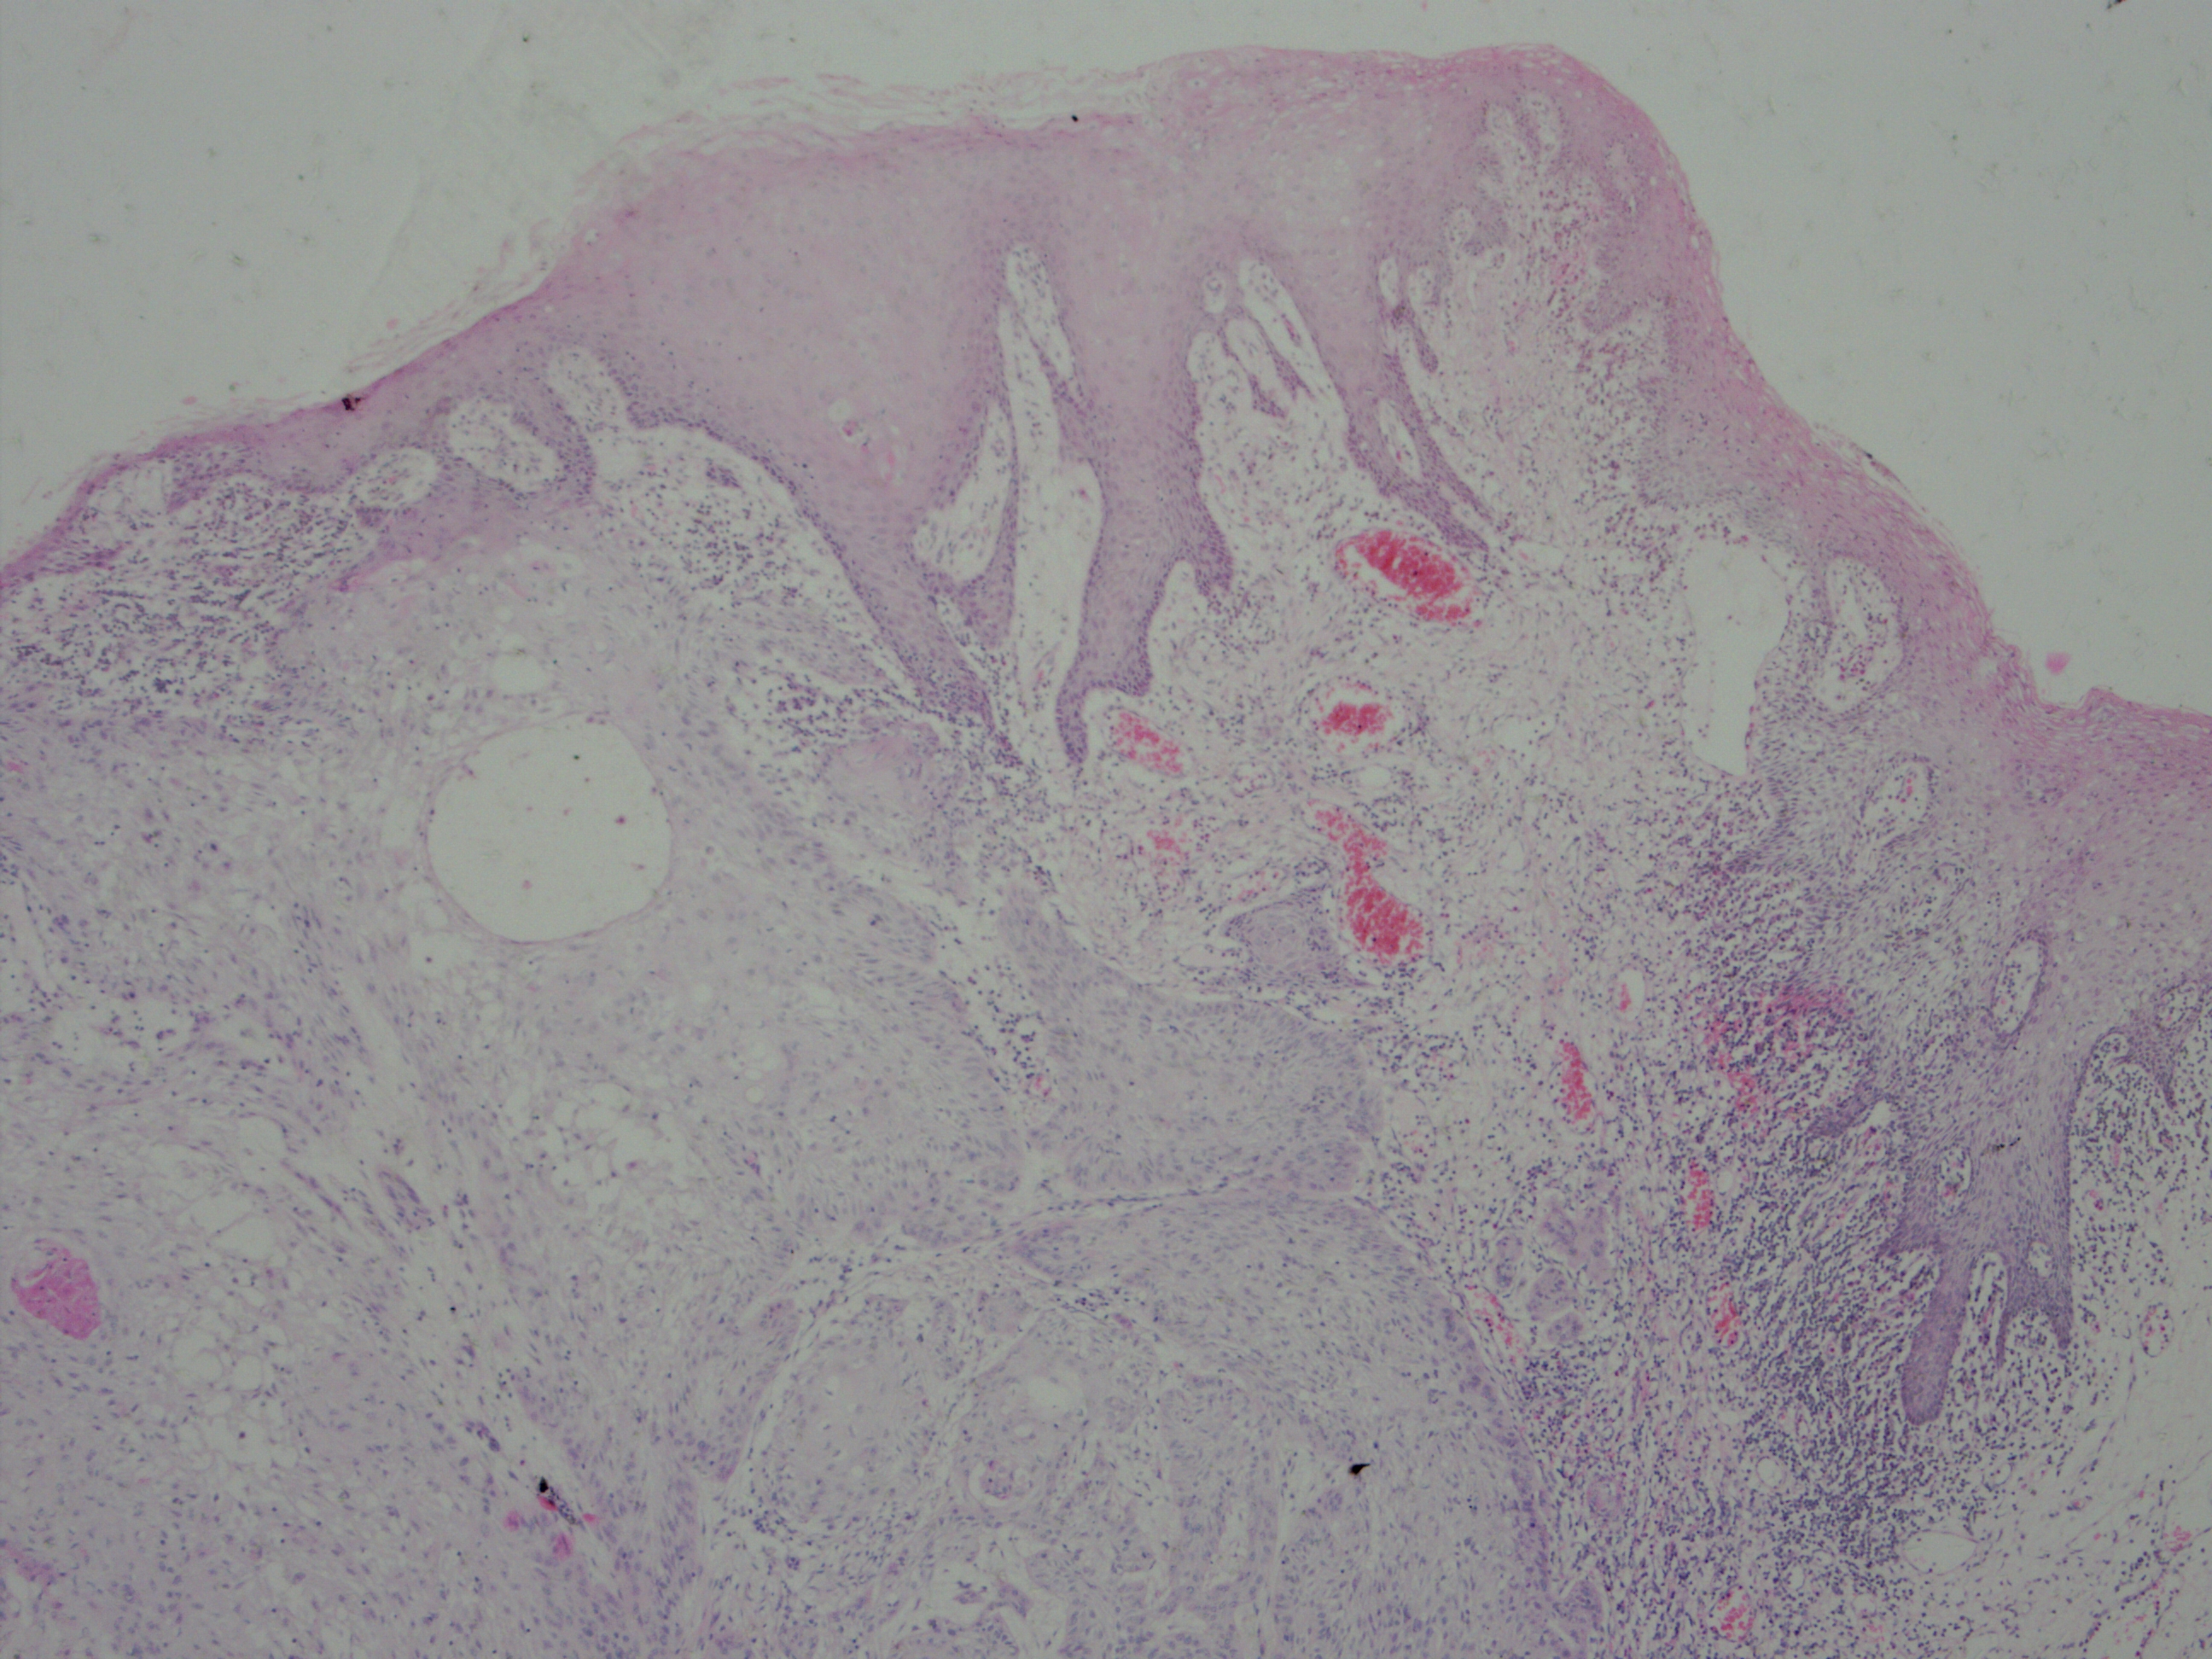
Image 1: H&E stain, original magnification ×40.
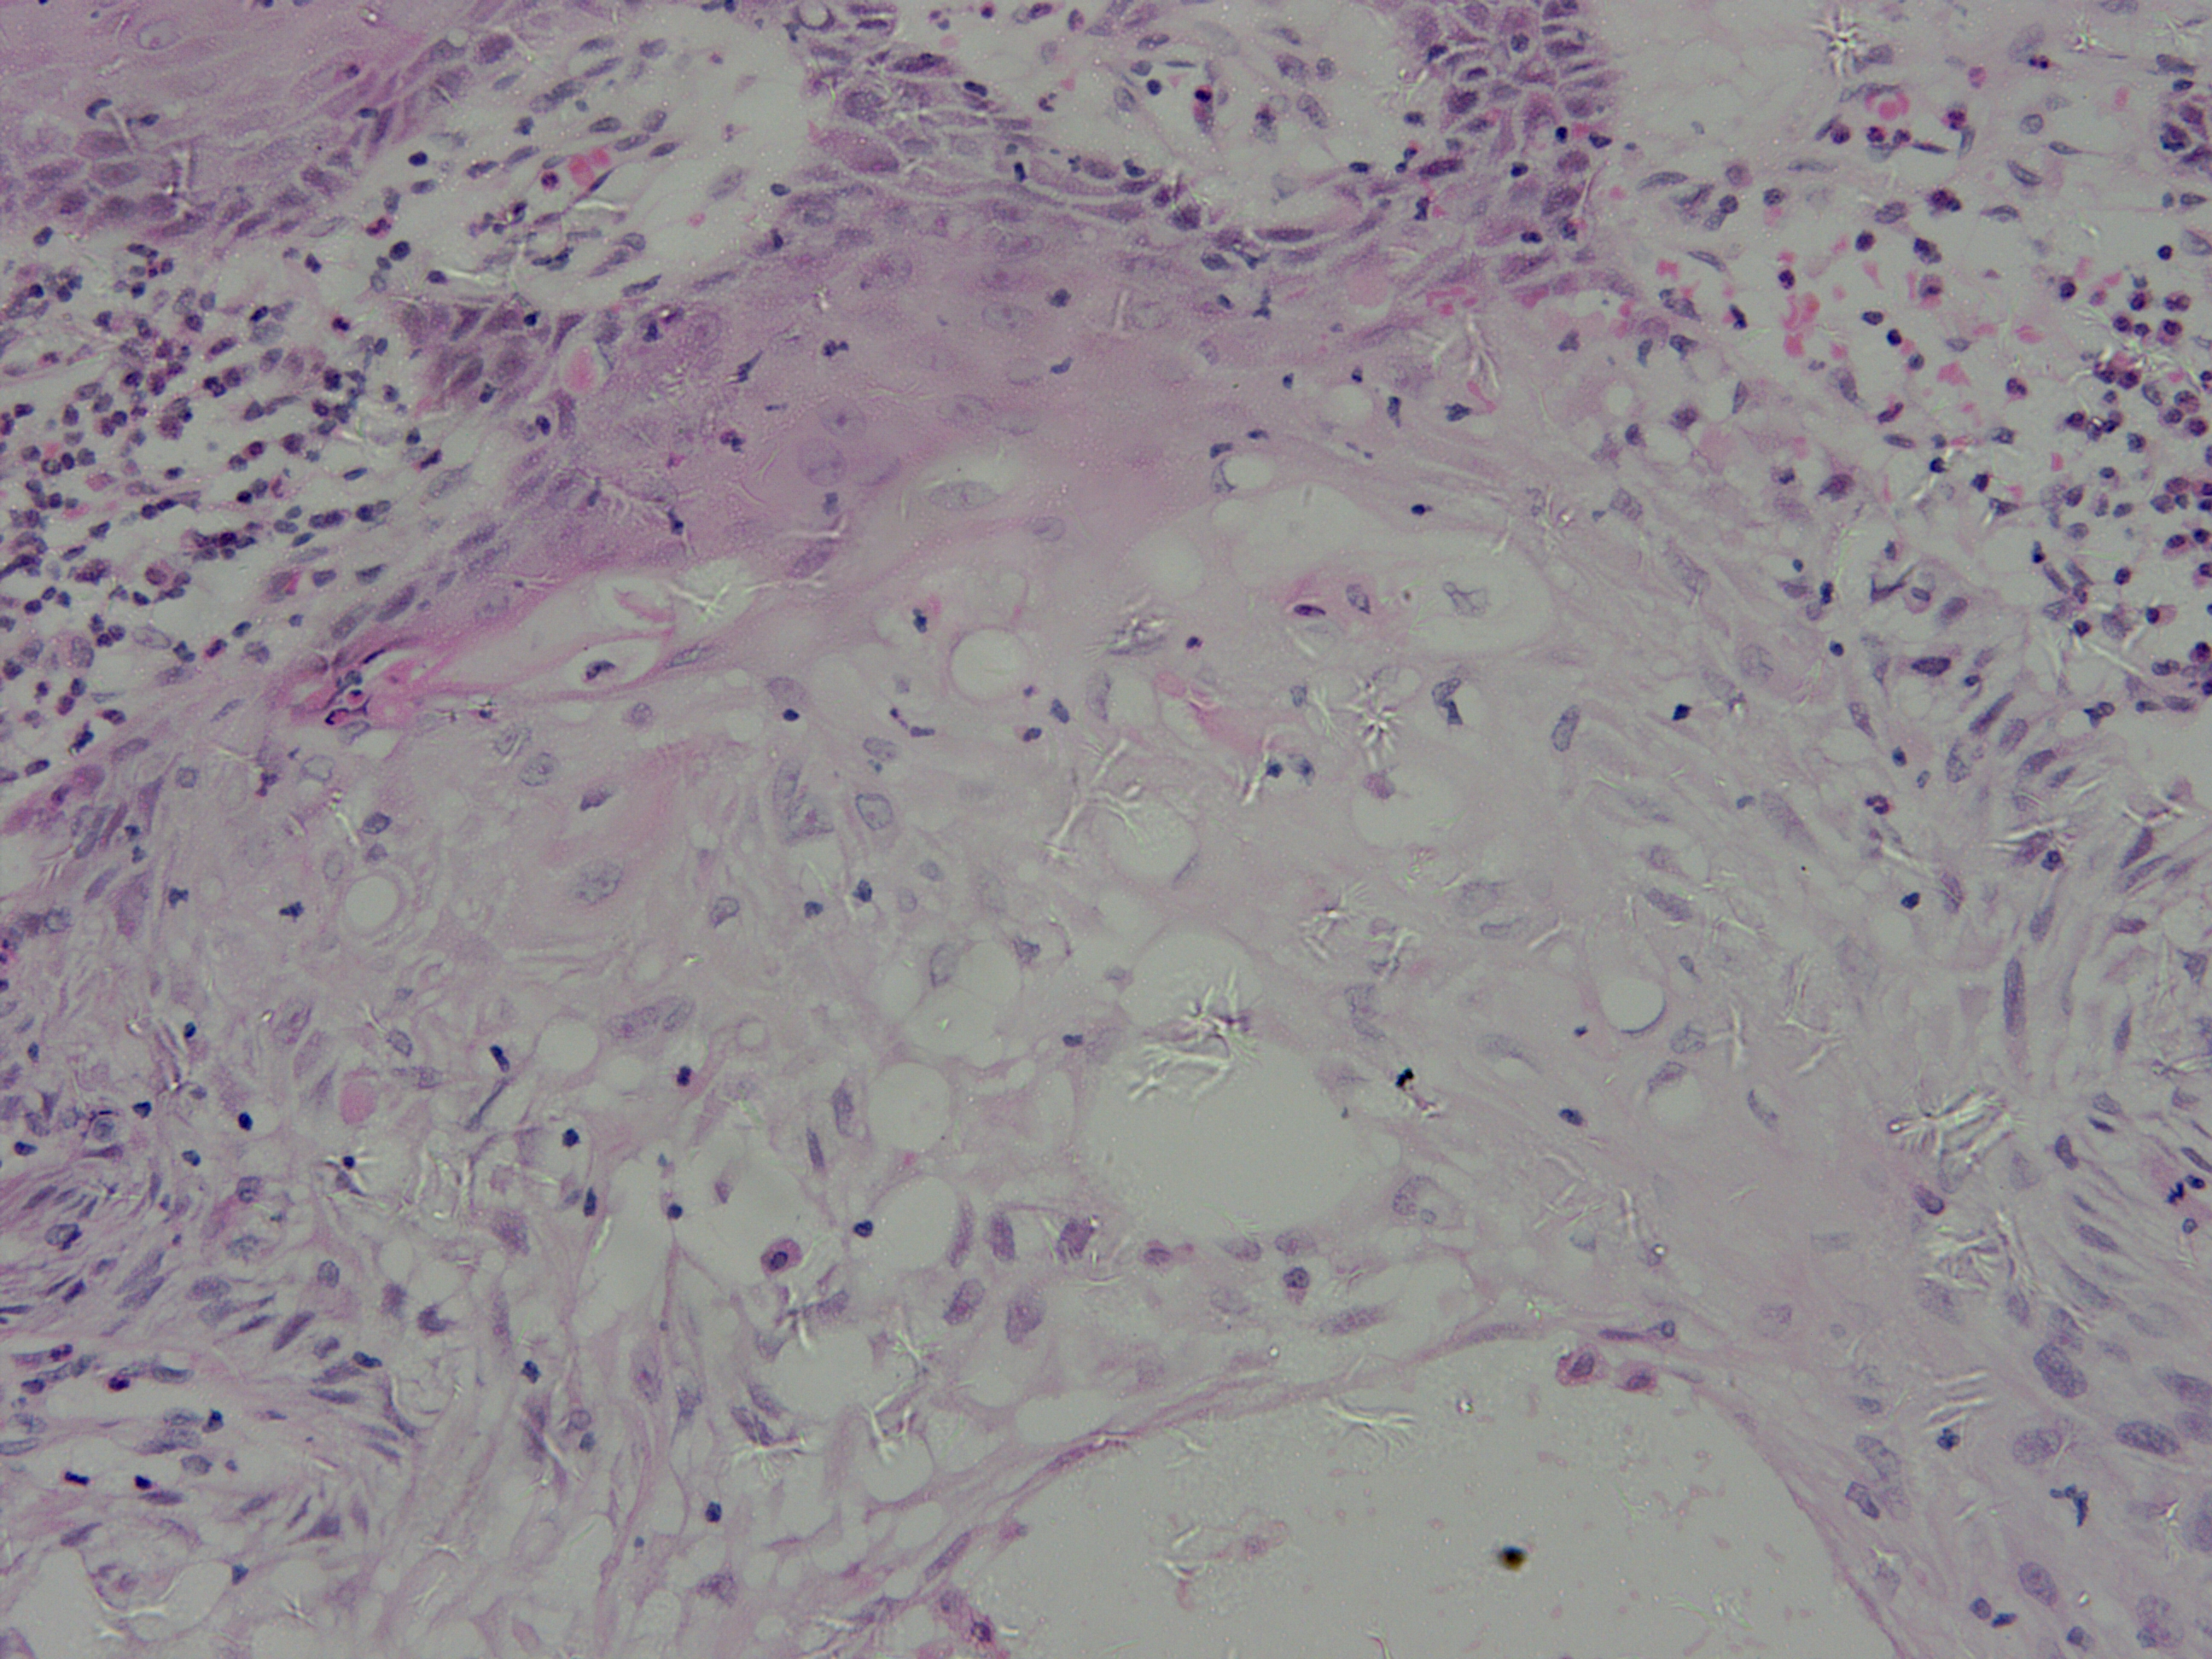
Image 2: H&E stain, original magnification ×200.
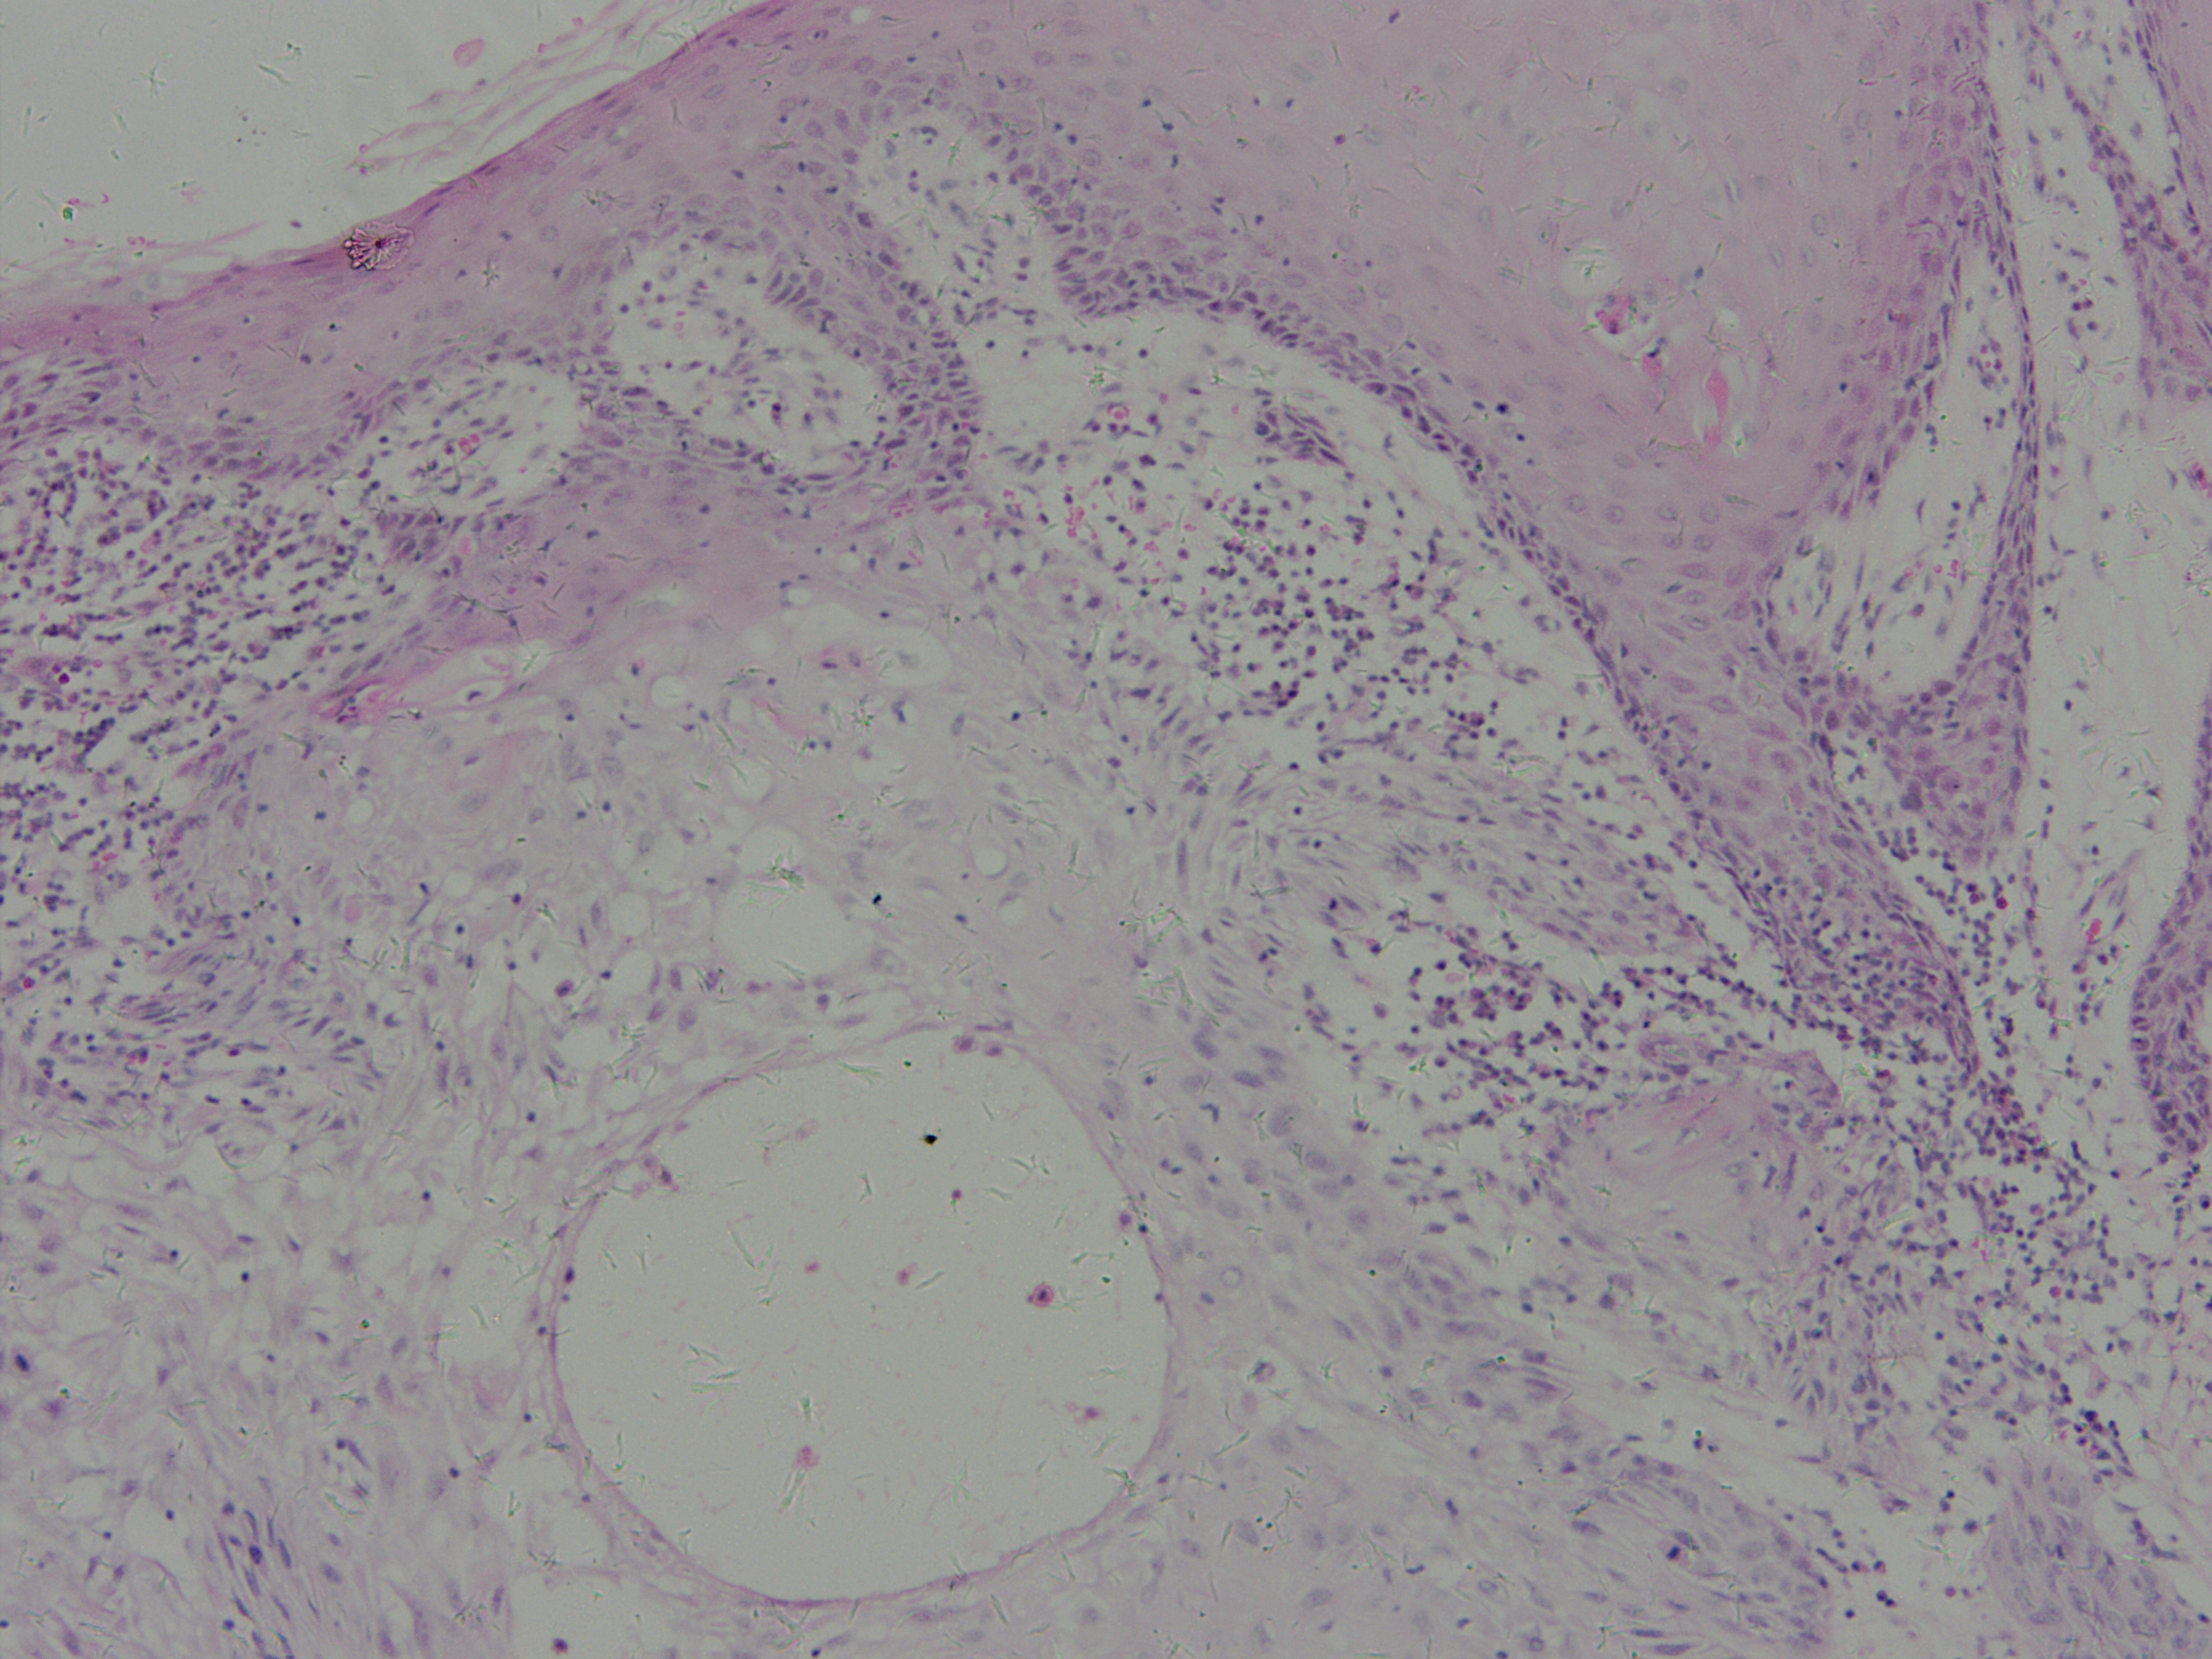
Image 3: H&E stain, original magnification ×100.
Histology of a lesion of the gingiva or jaw (H&E). The pathologist photographed the tumor.
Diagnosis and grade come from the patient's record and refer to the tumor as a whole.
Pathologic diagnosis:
Well differentiated squamous cell carcinoma (G1).